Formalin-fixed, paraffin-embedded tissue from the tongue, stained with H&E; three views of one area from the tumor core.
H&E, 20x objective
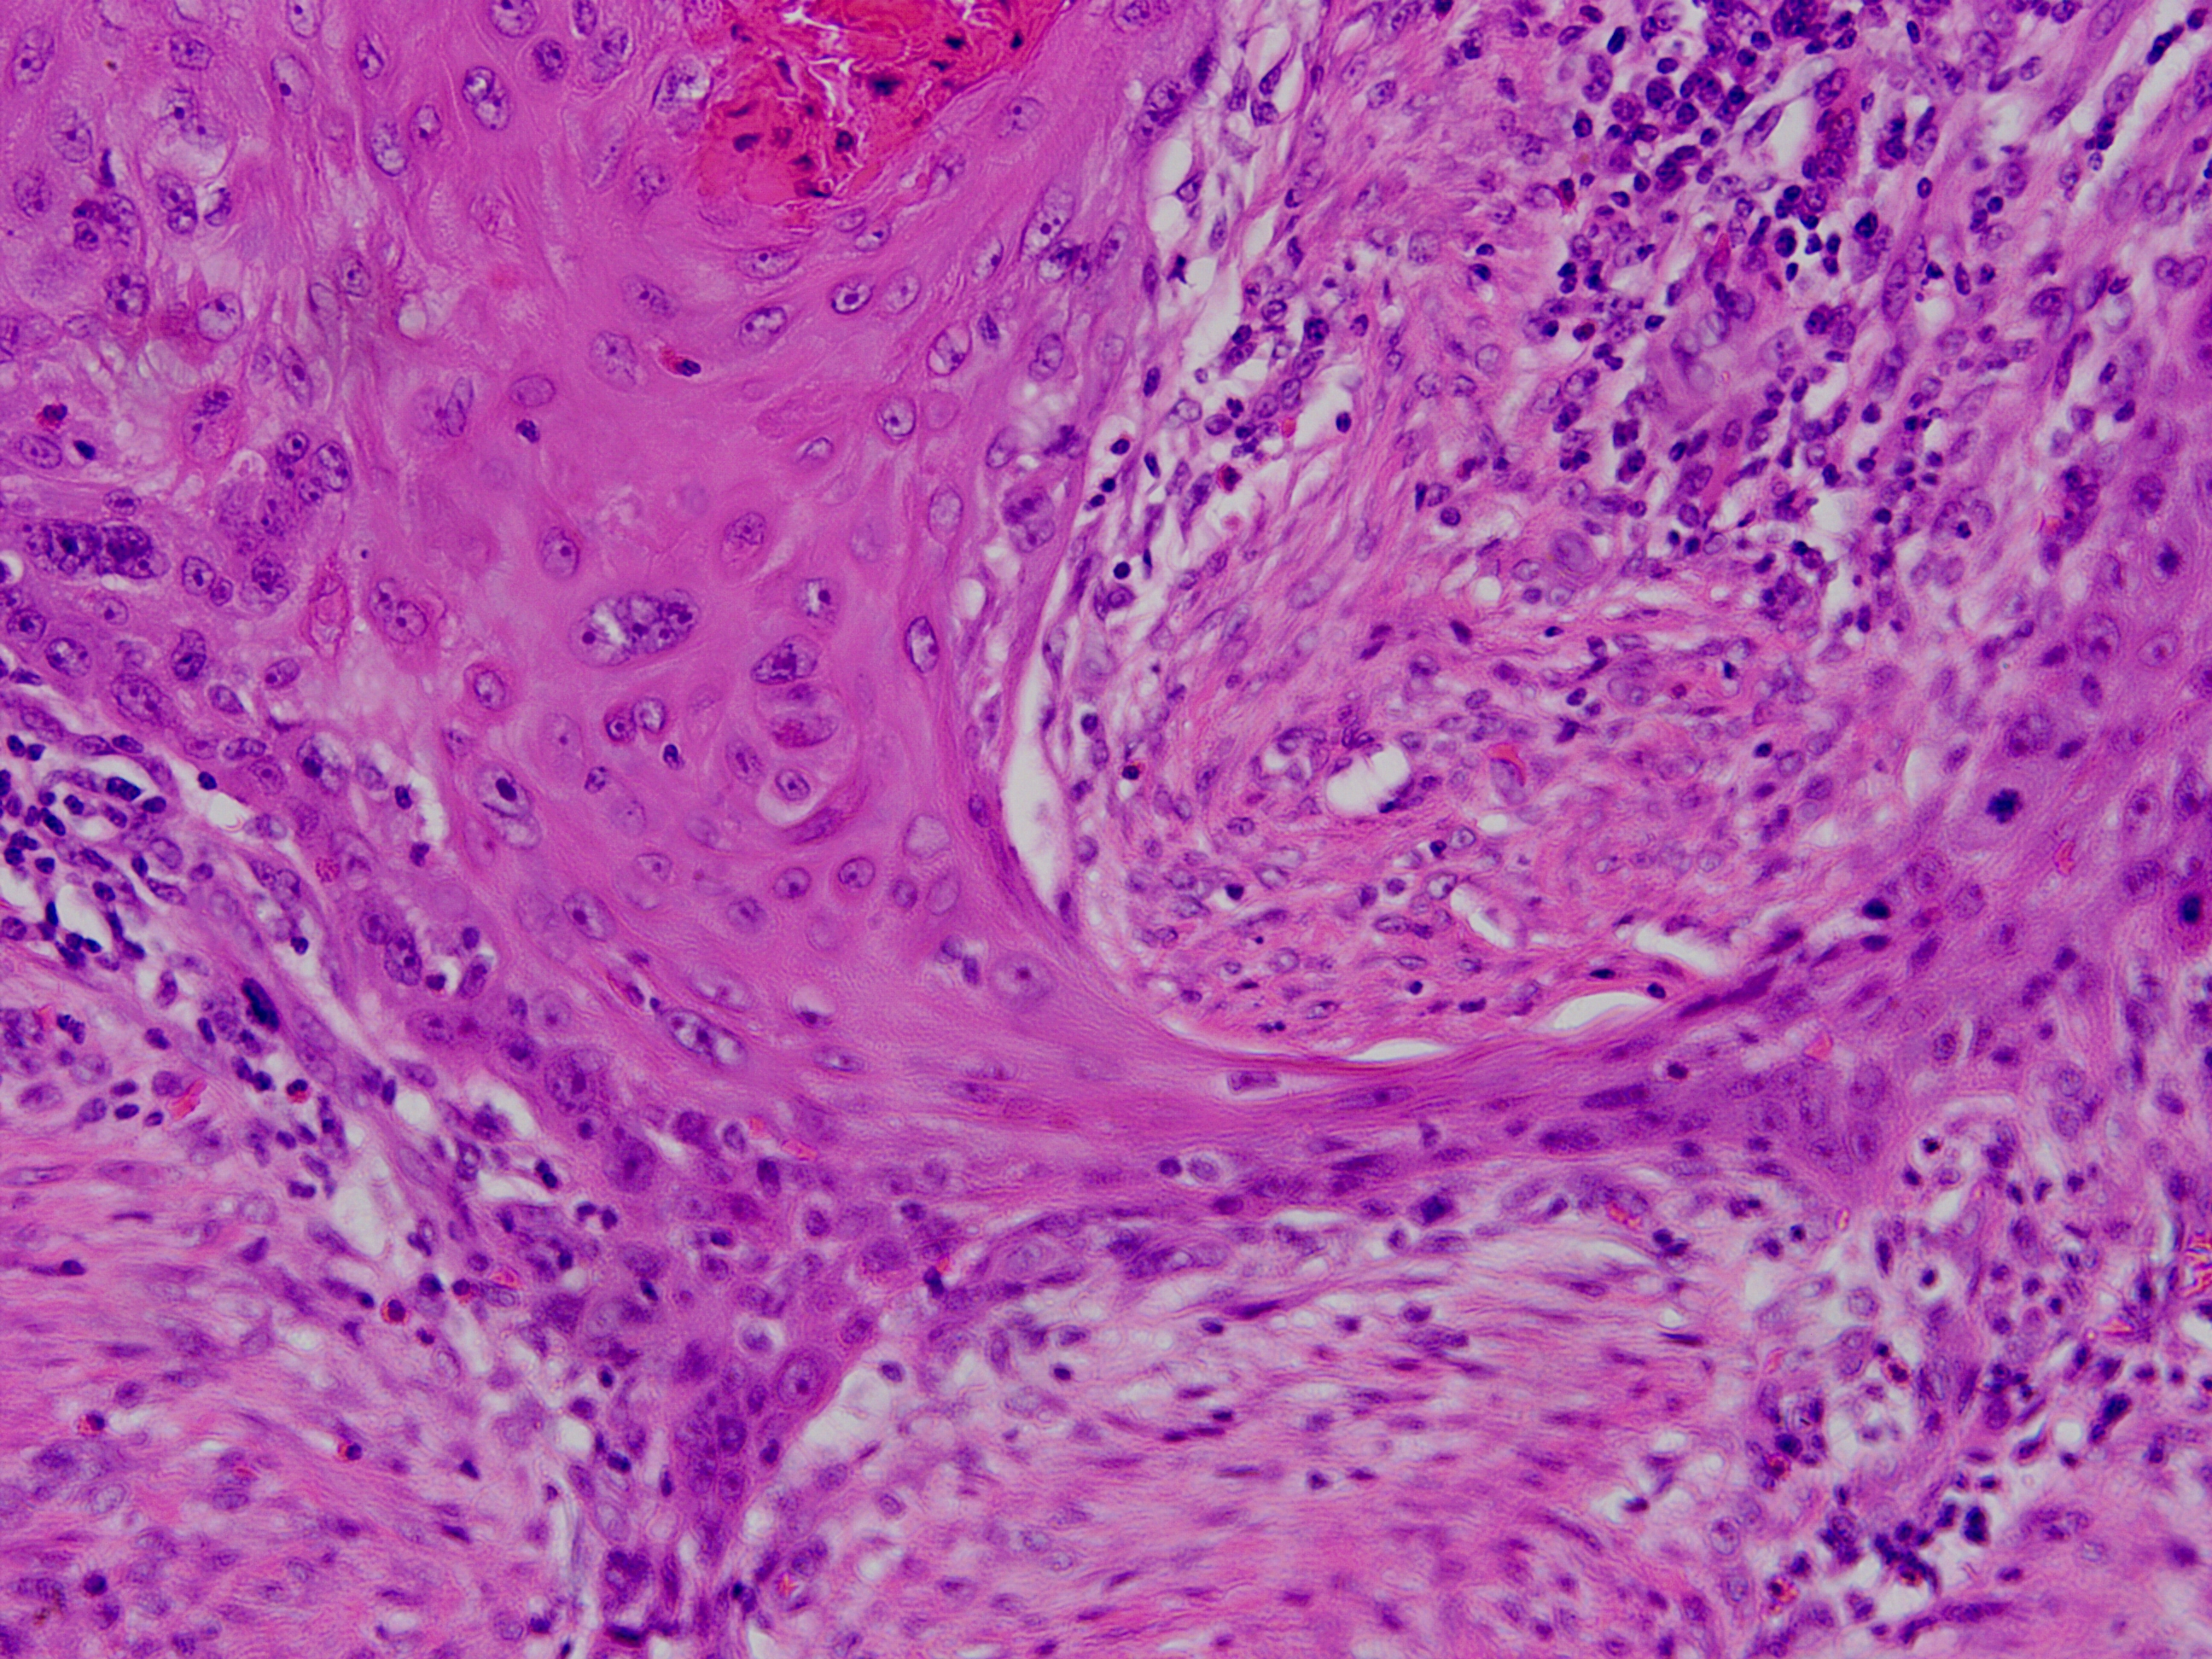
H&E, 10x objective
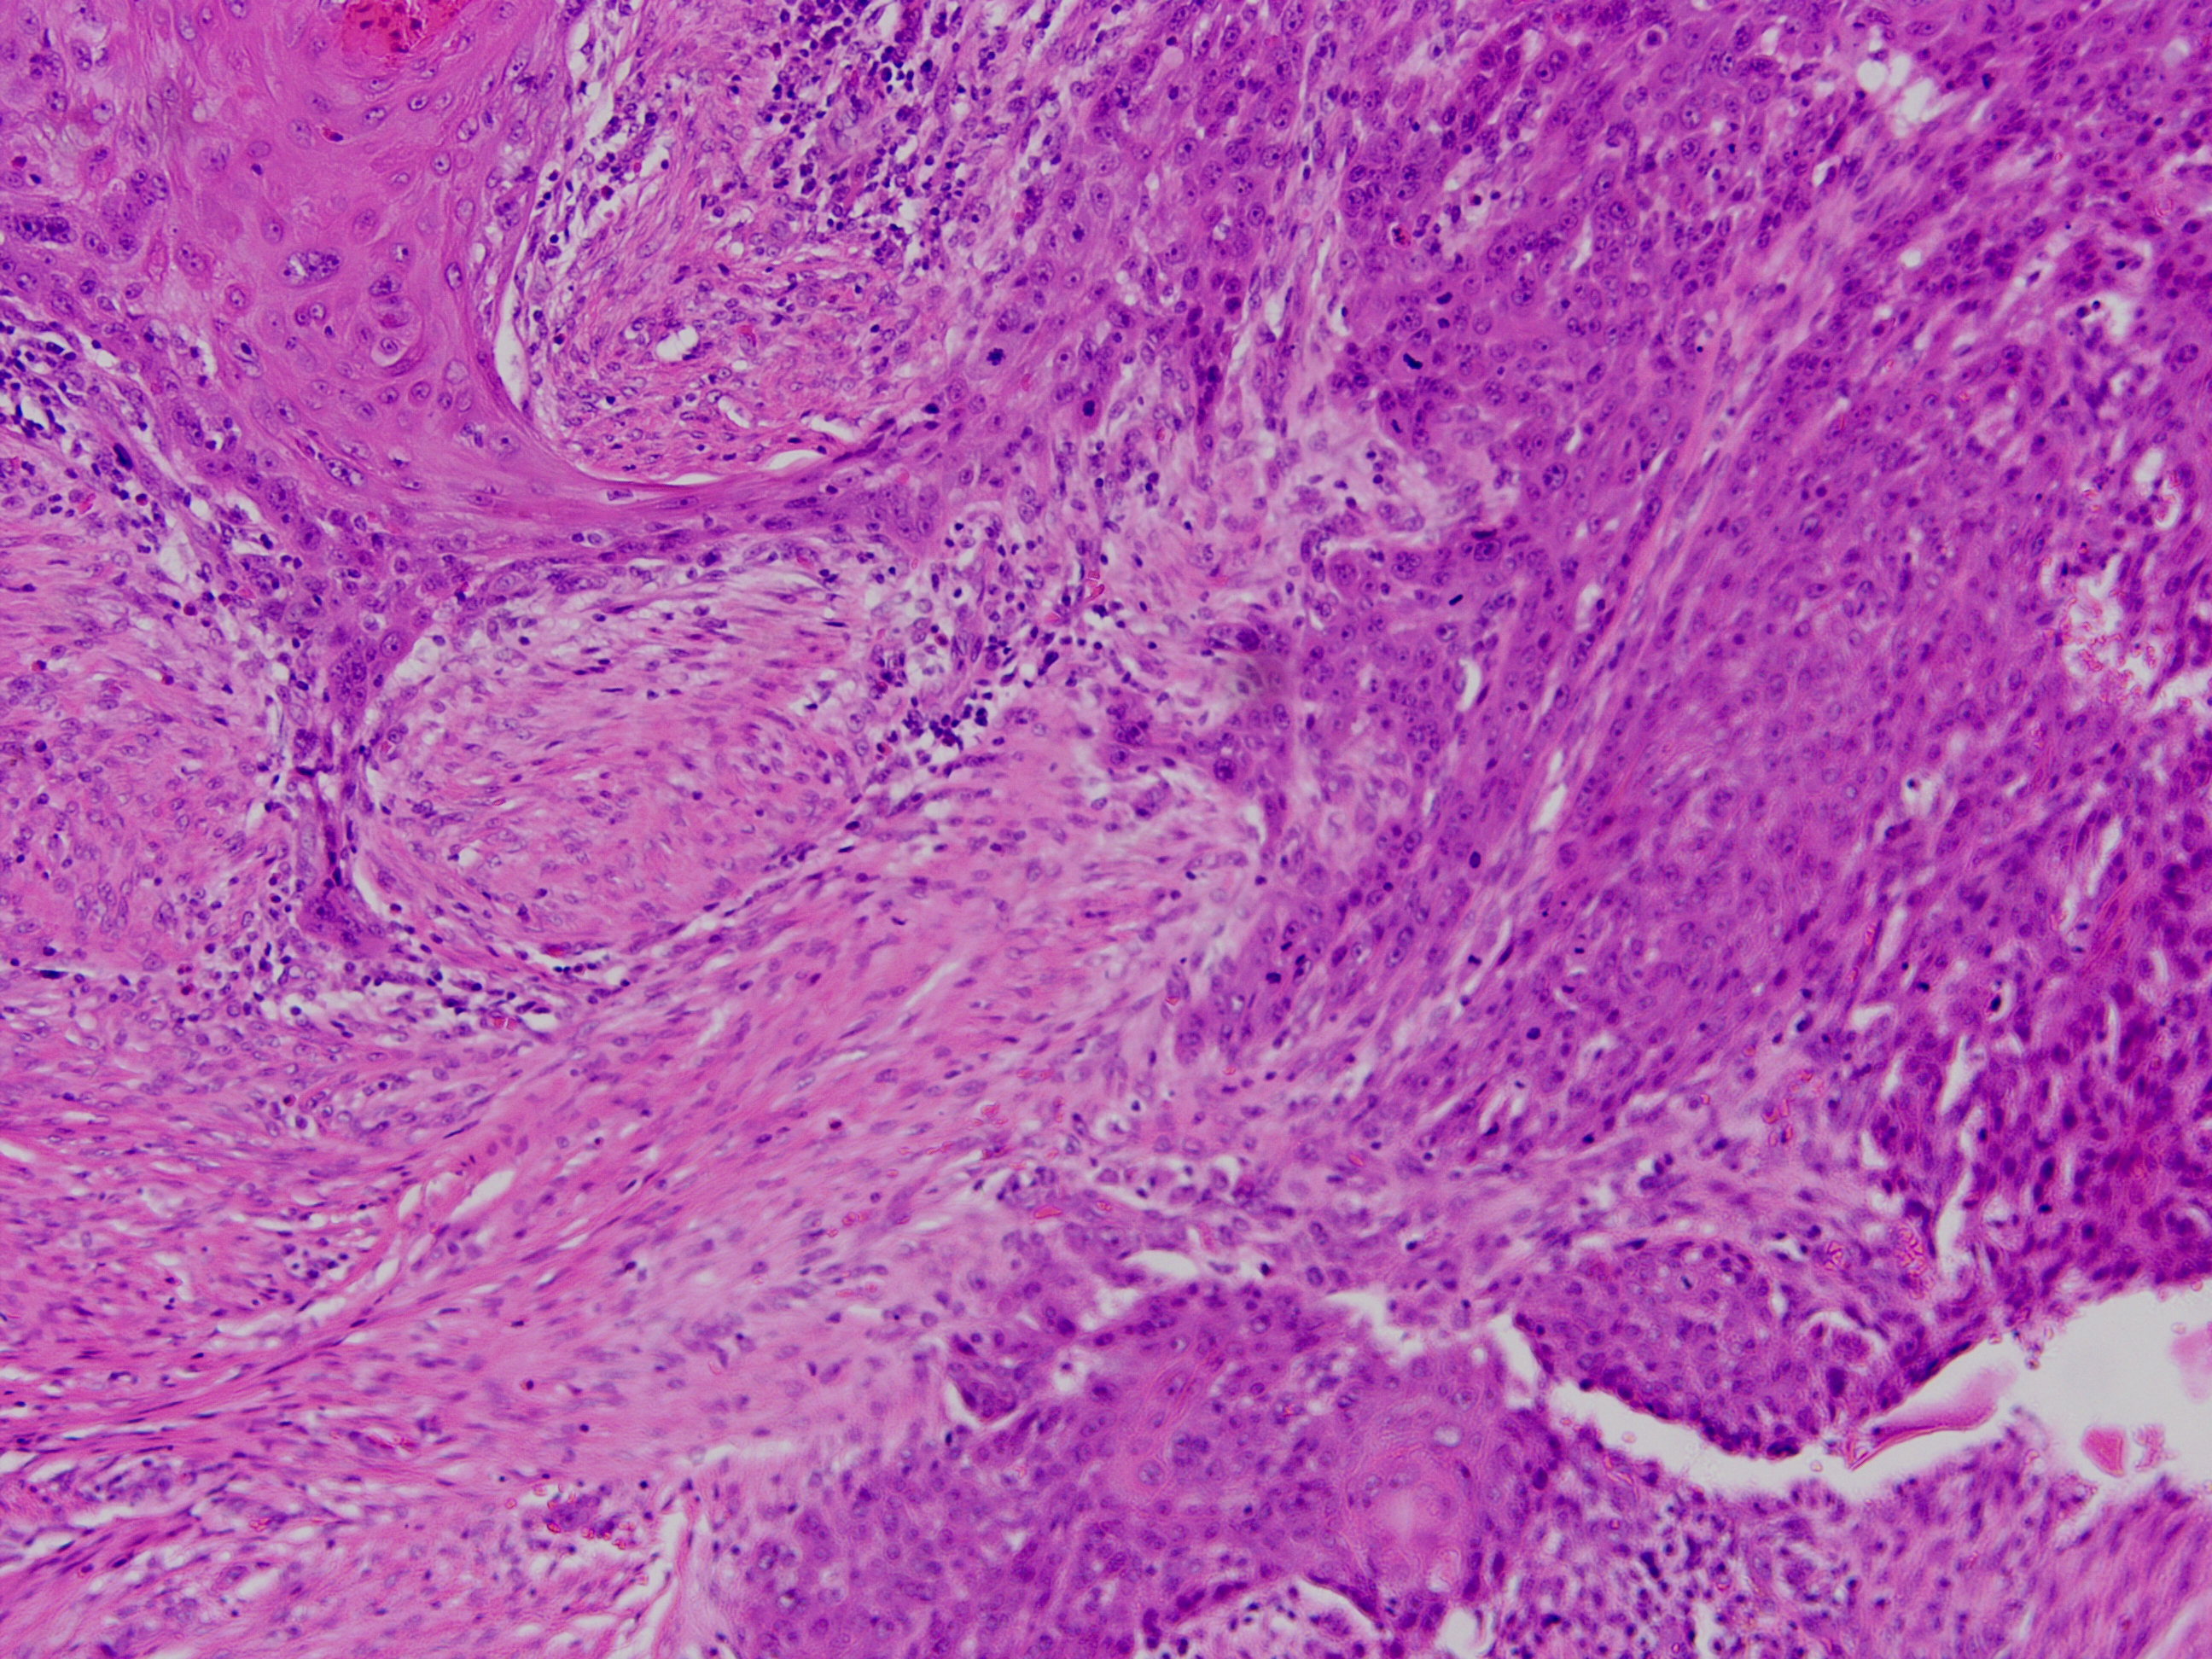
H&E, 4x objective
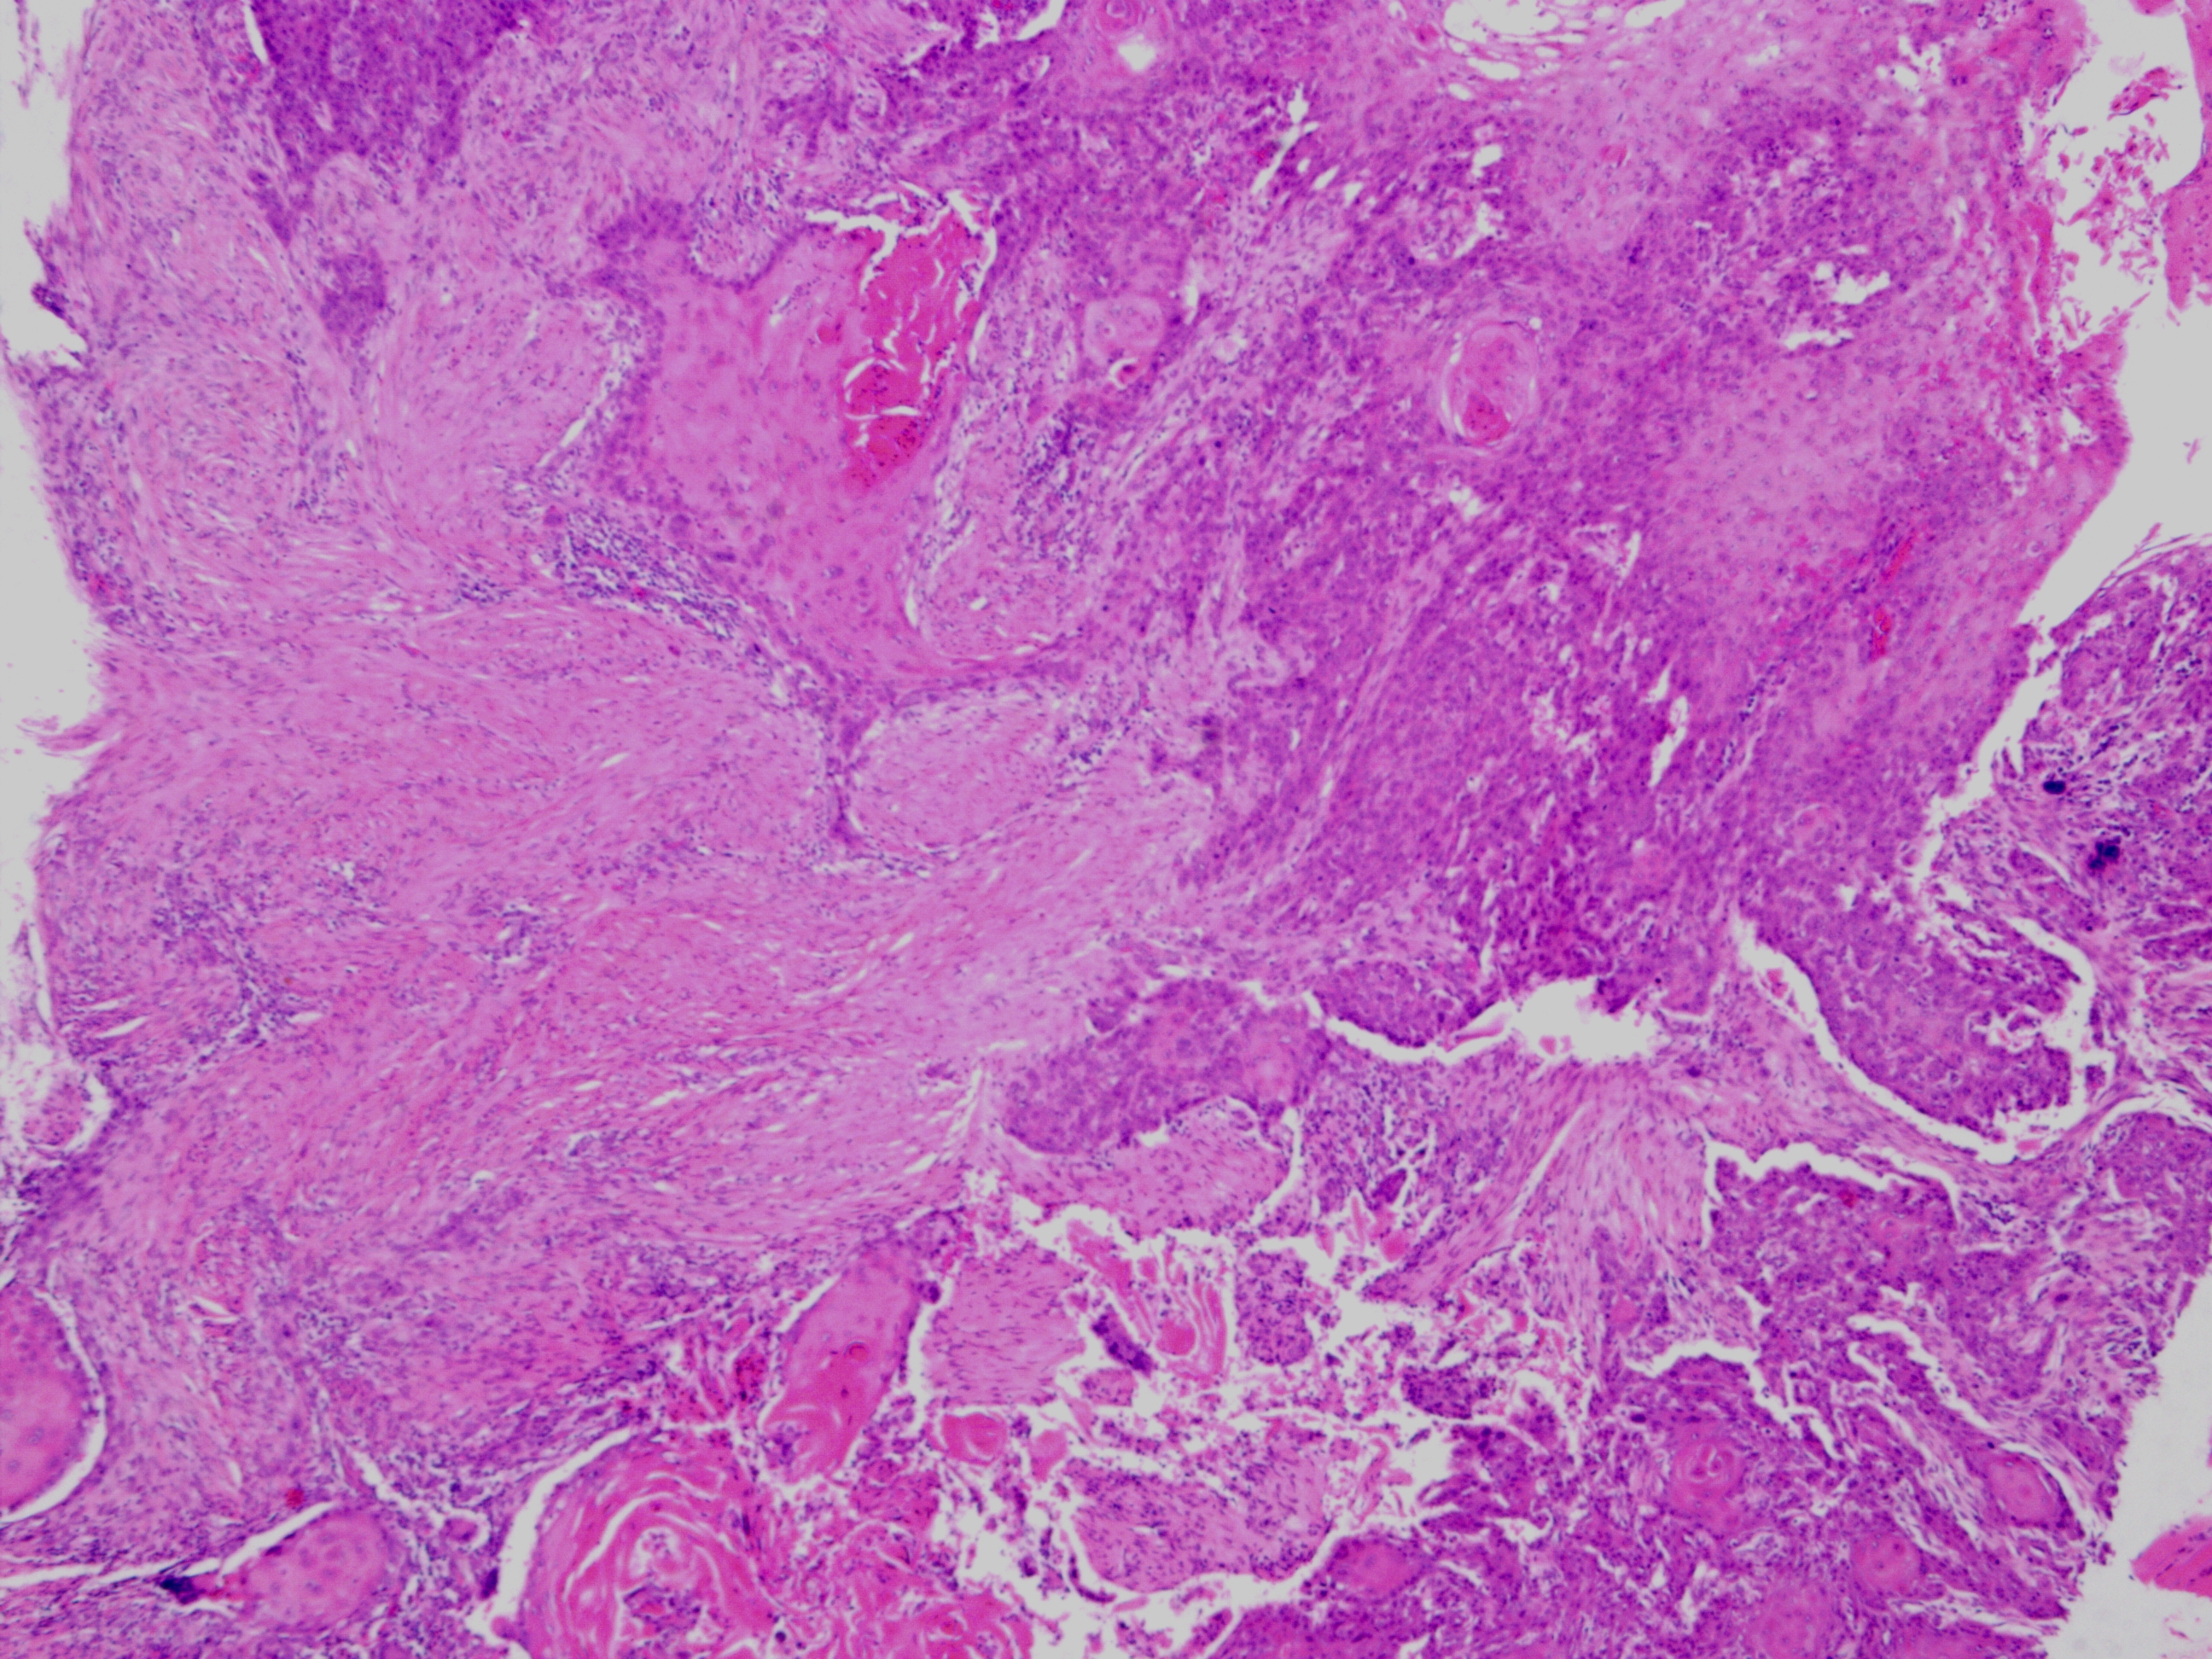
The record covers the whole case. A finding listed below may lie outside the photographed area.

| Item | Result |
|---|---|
| Diagnosis | squamous cell carcinoma |
| Histologic grade | moderately differentiated |
| Intravascular tumor emboli | not noted |
| Perineural invasion | not noted |
| Metastasis to head and neck lymph nodes | not noted |
| Surgical margin | negative |